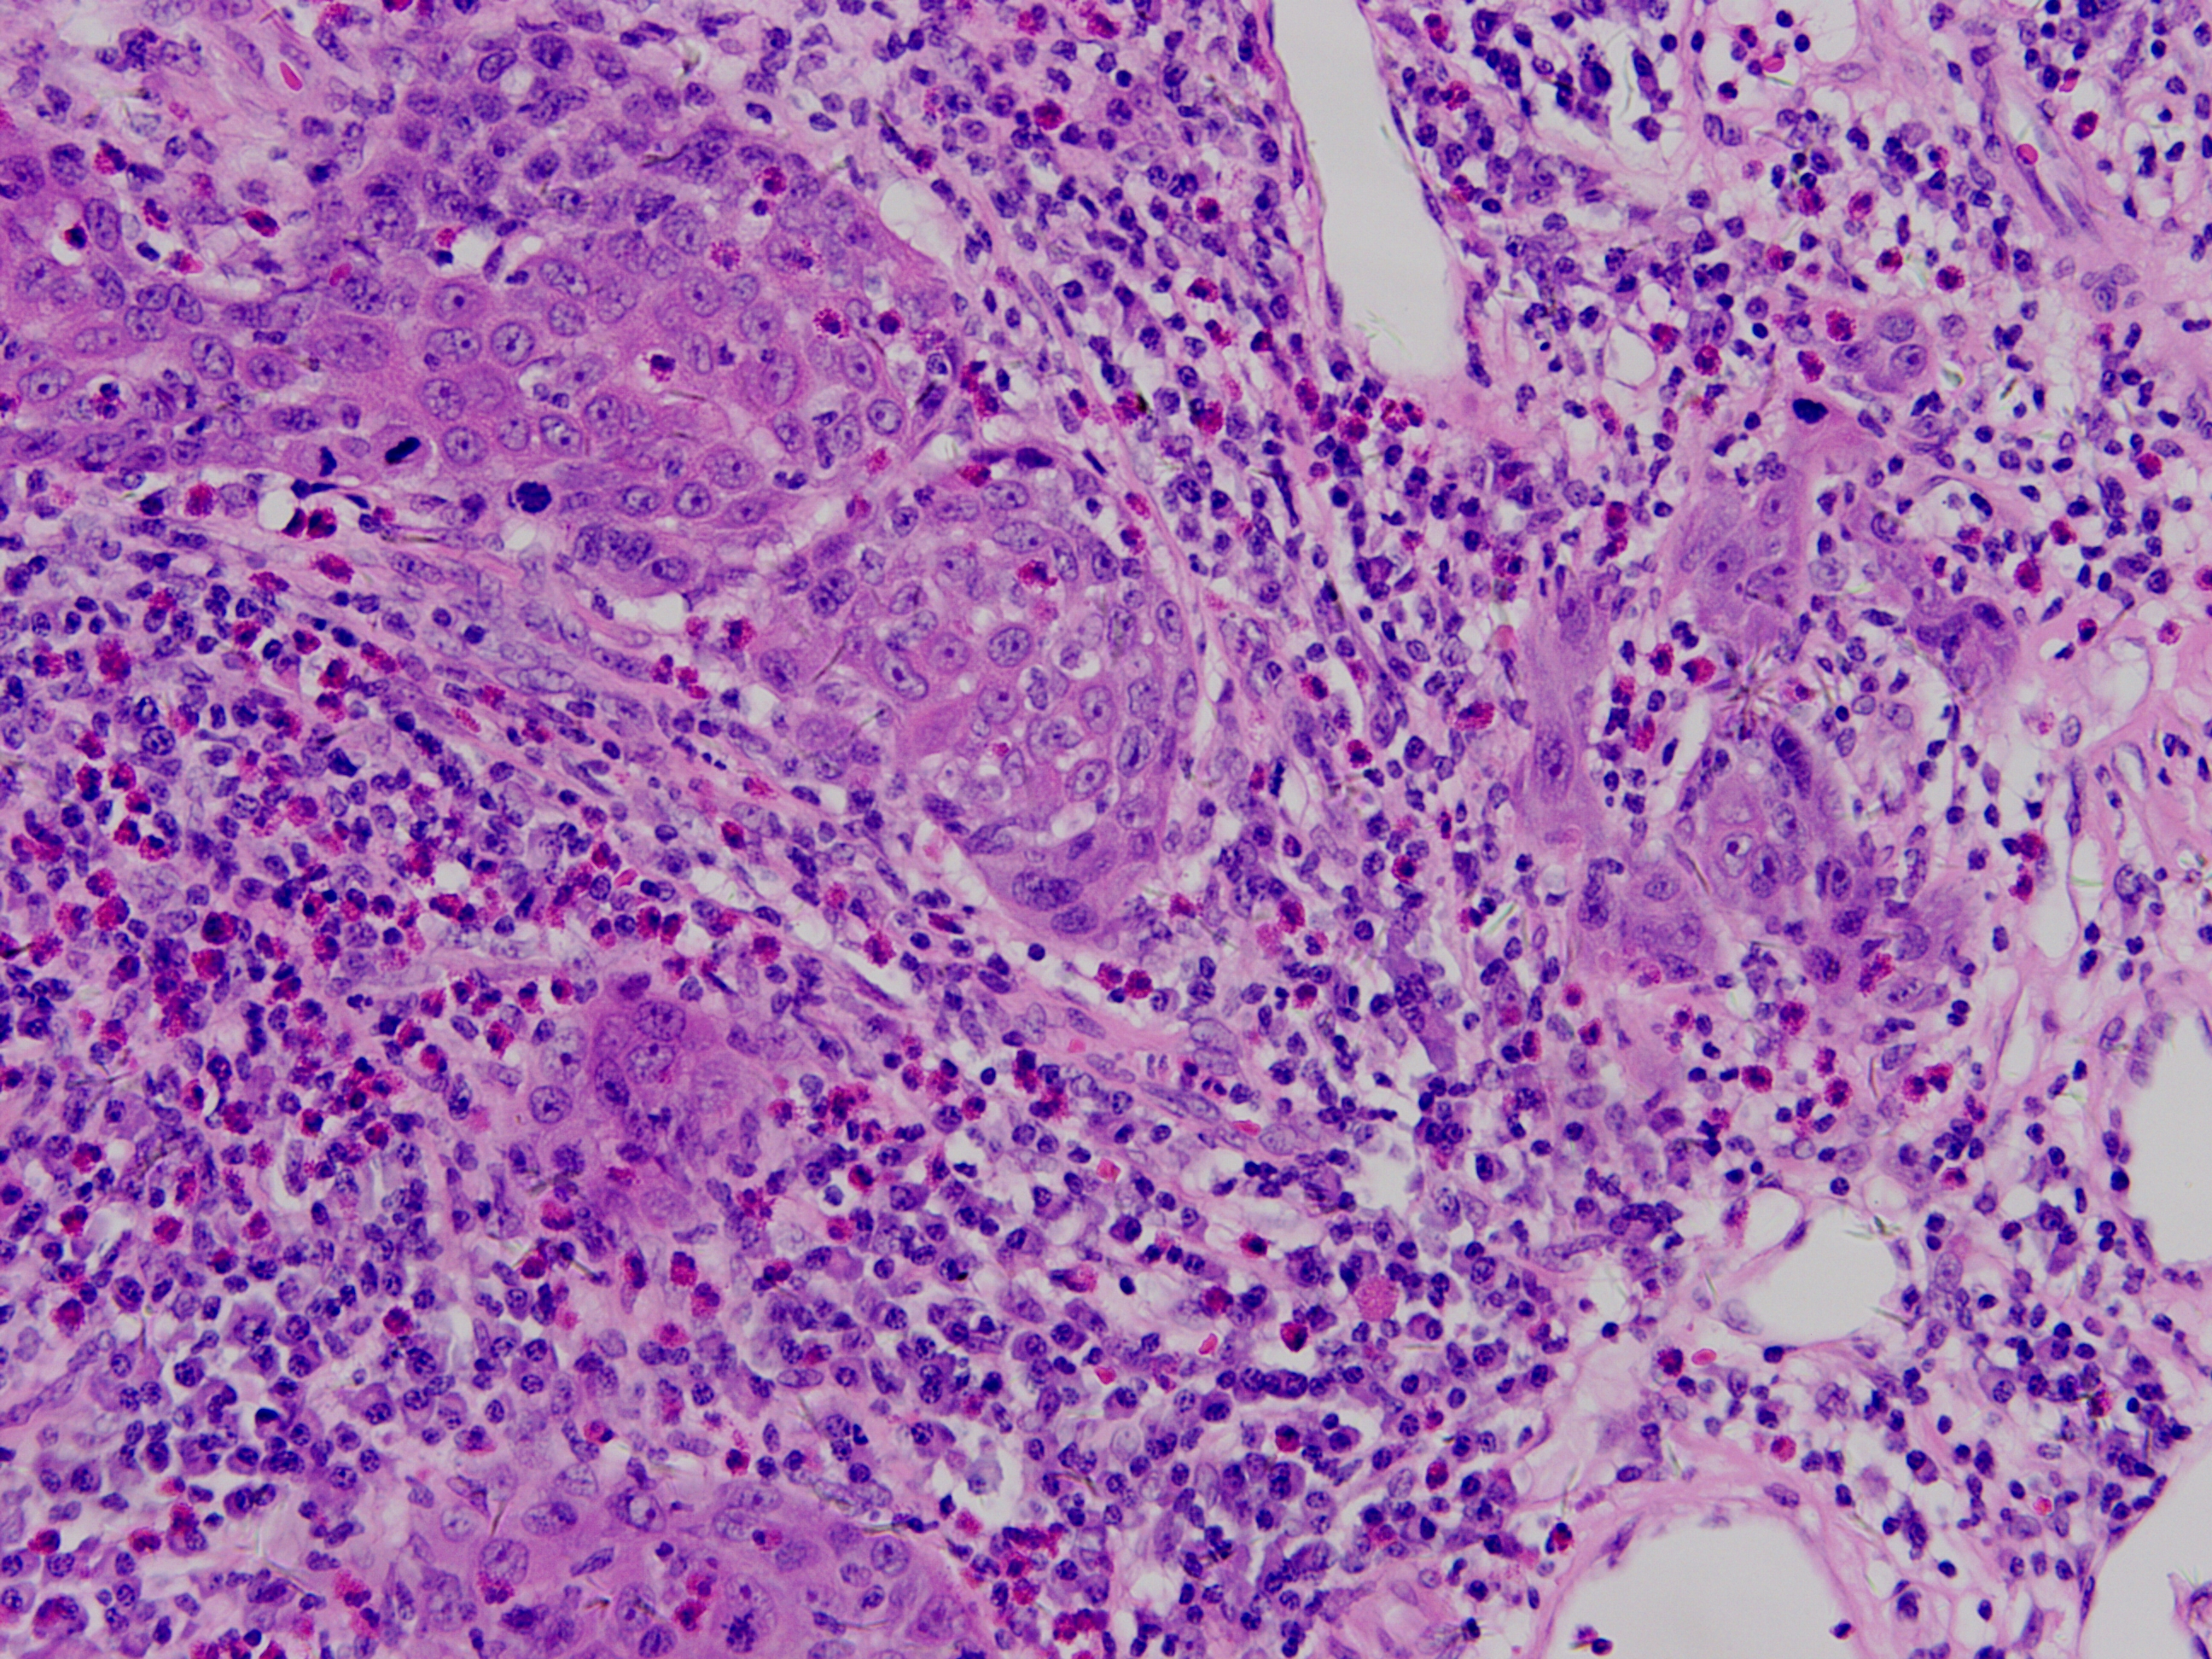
Image 1: H&E stain, original magnification x200.
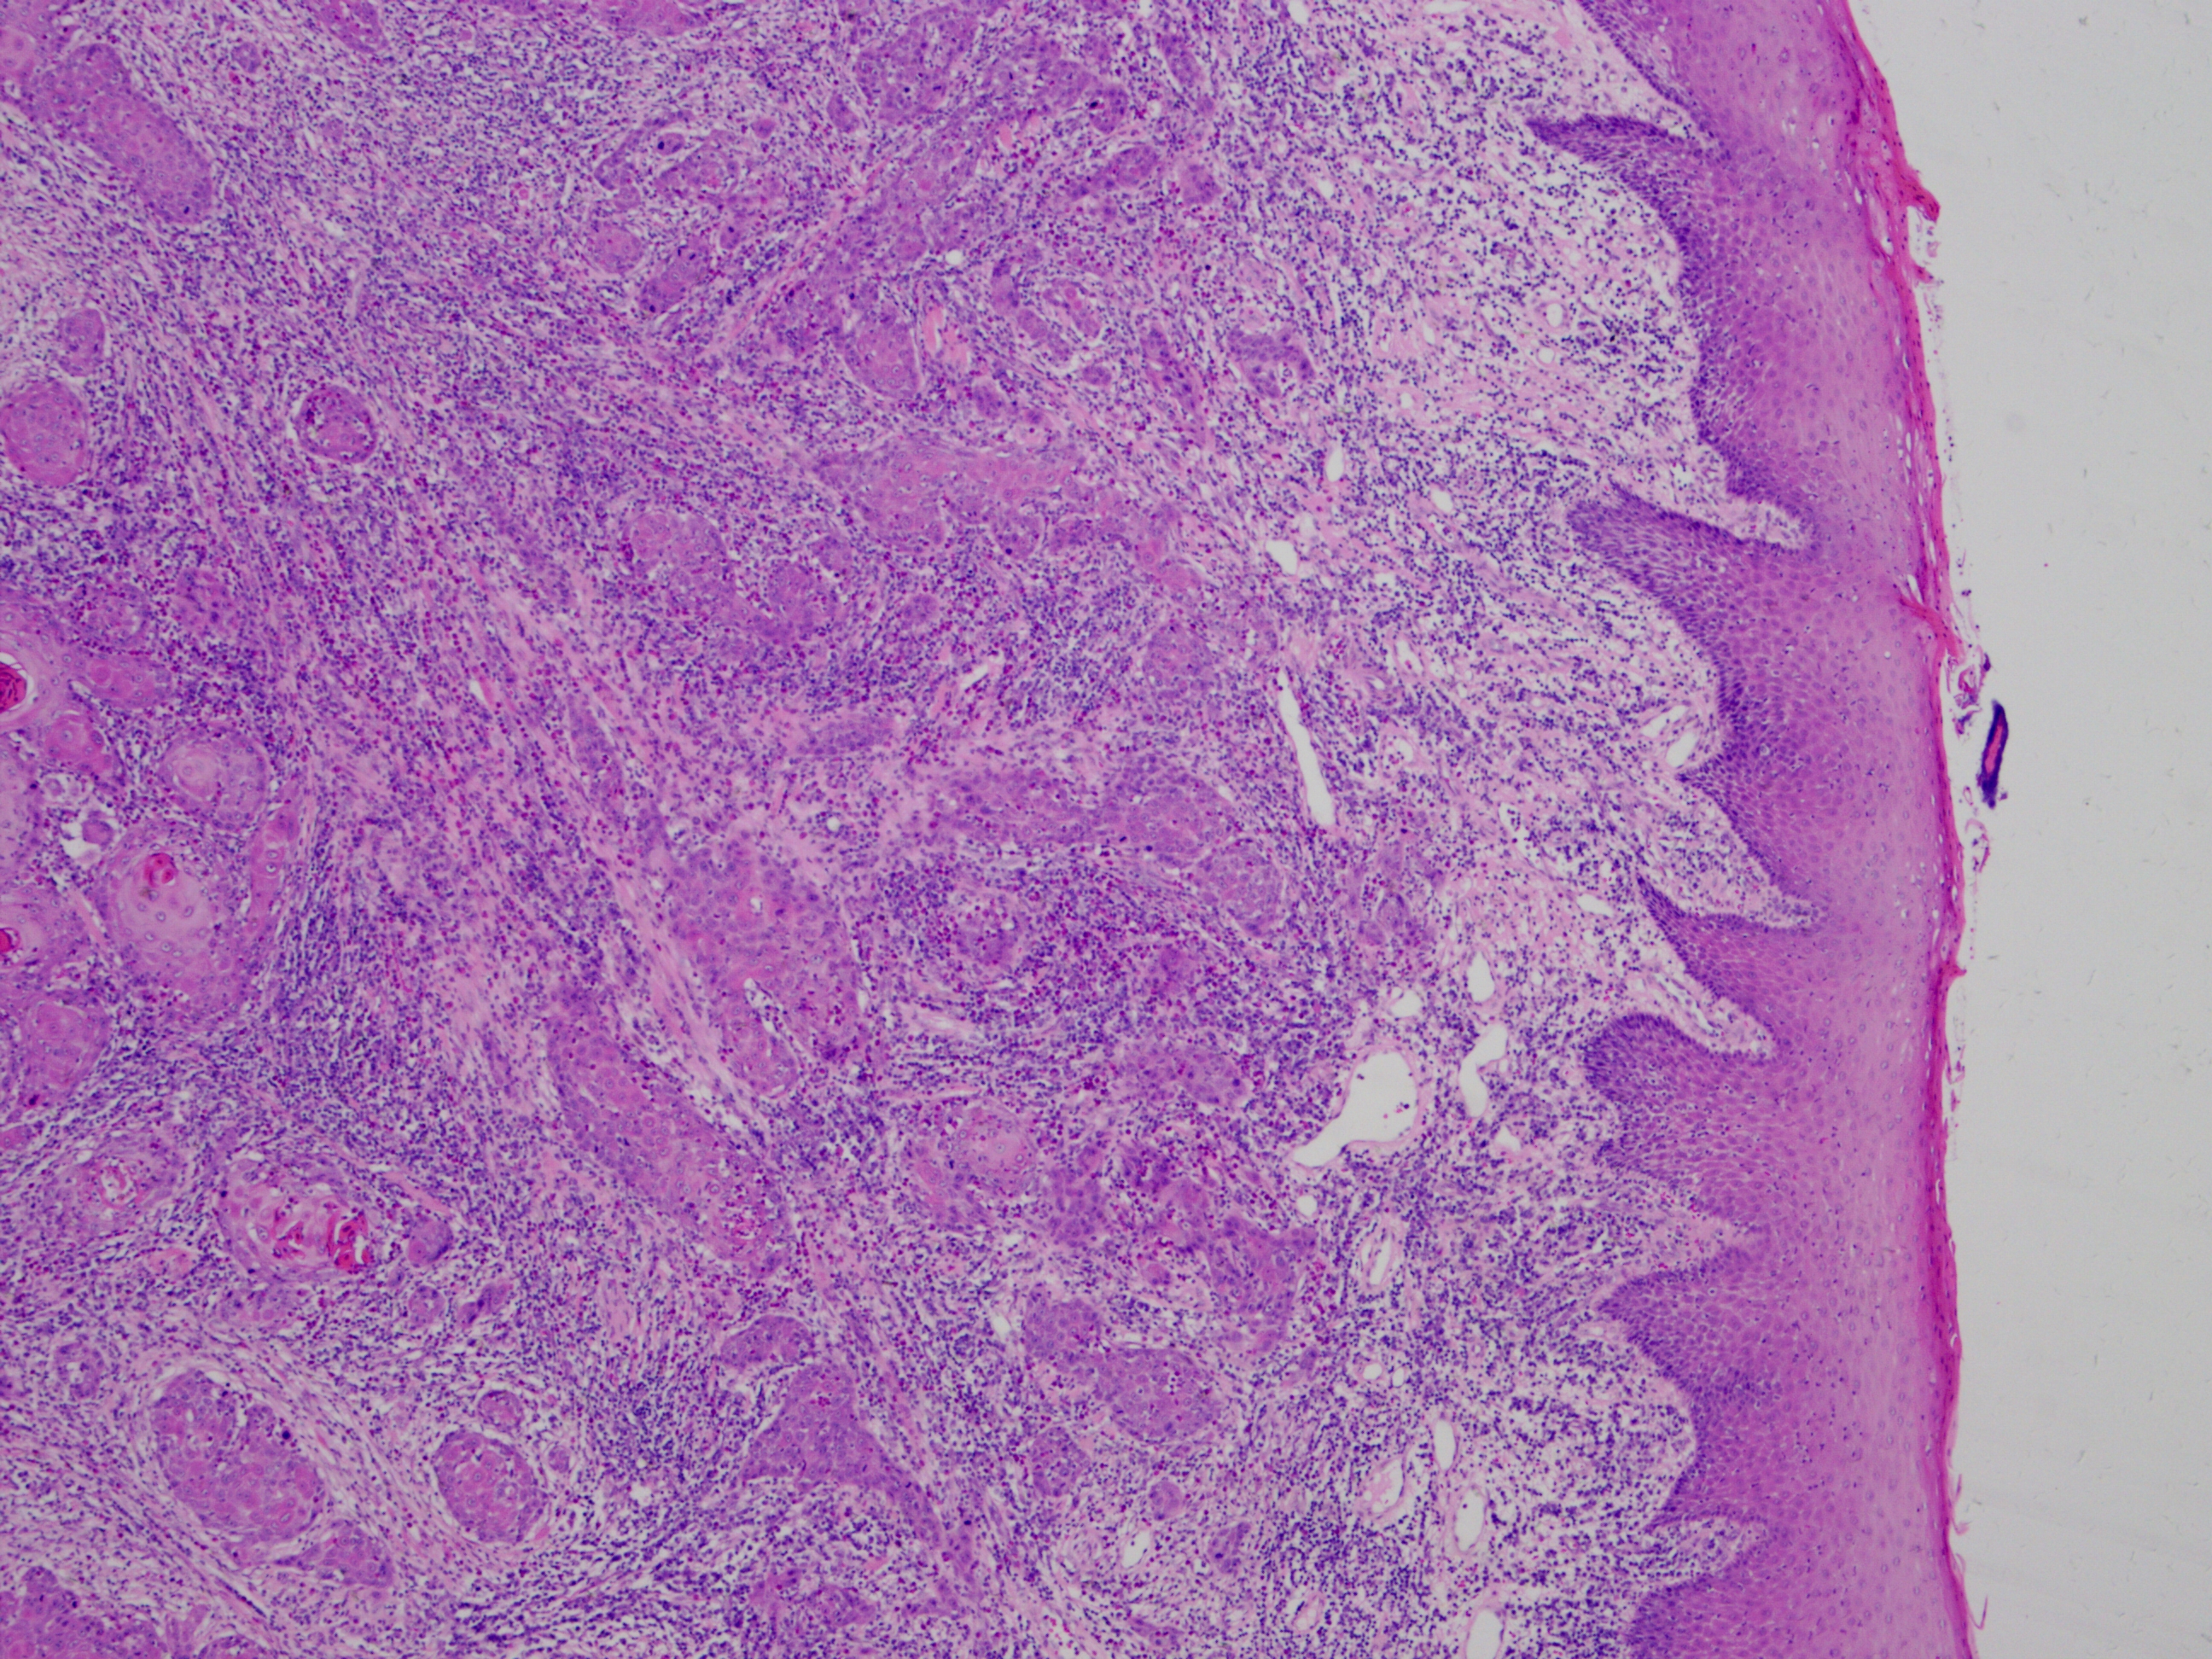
Image 2: H&E stain, original magnification x40.
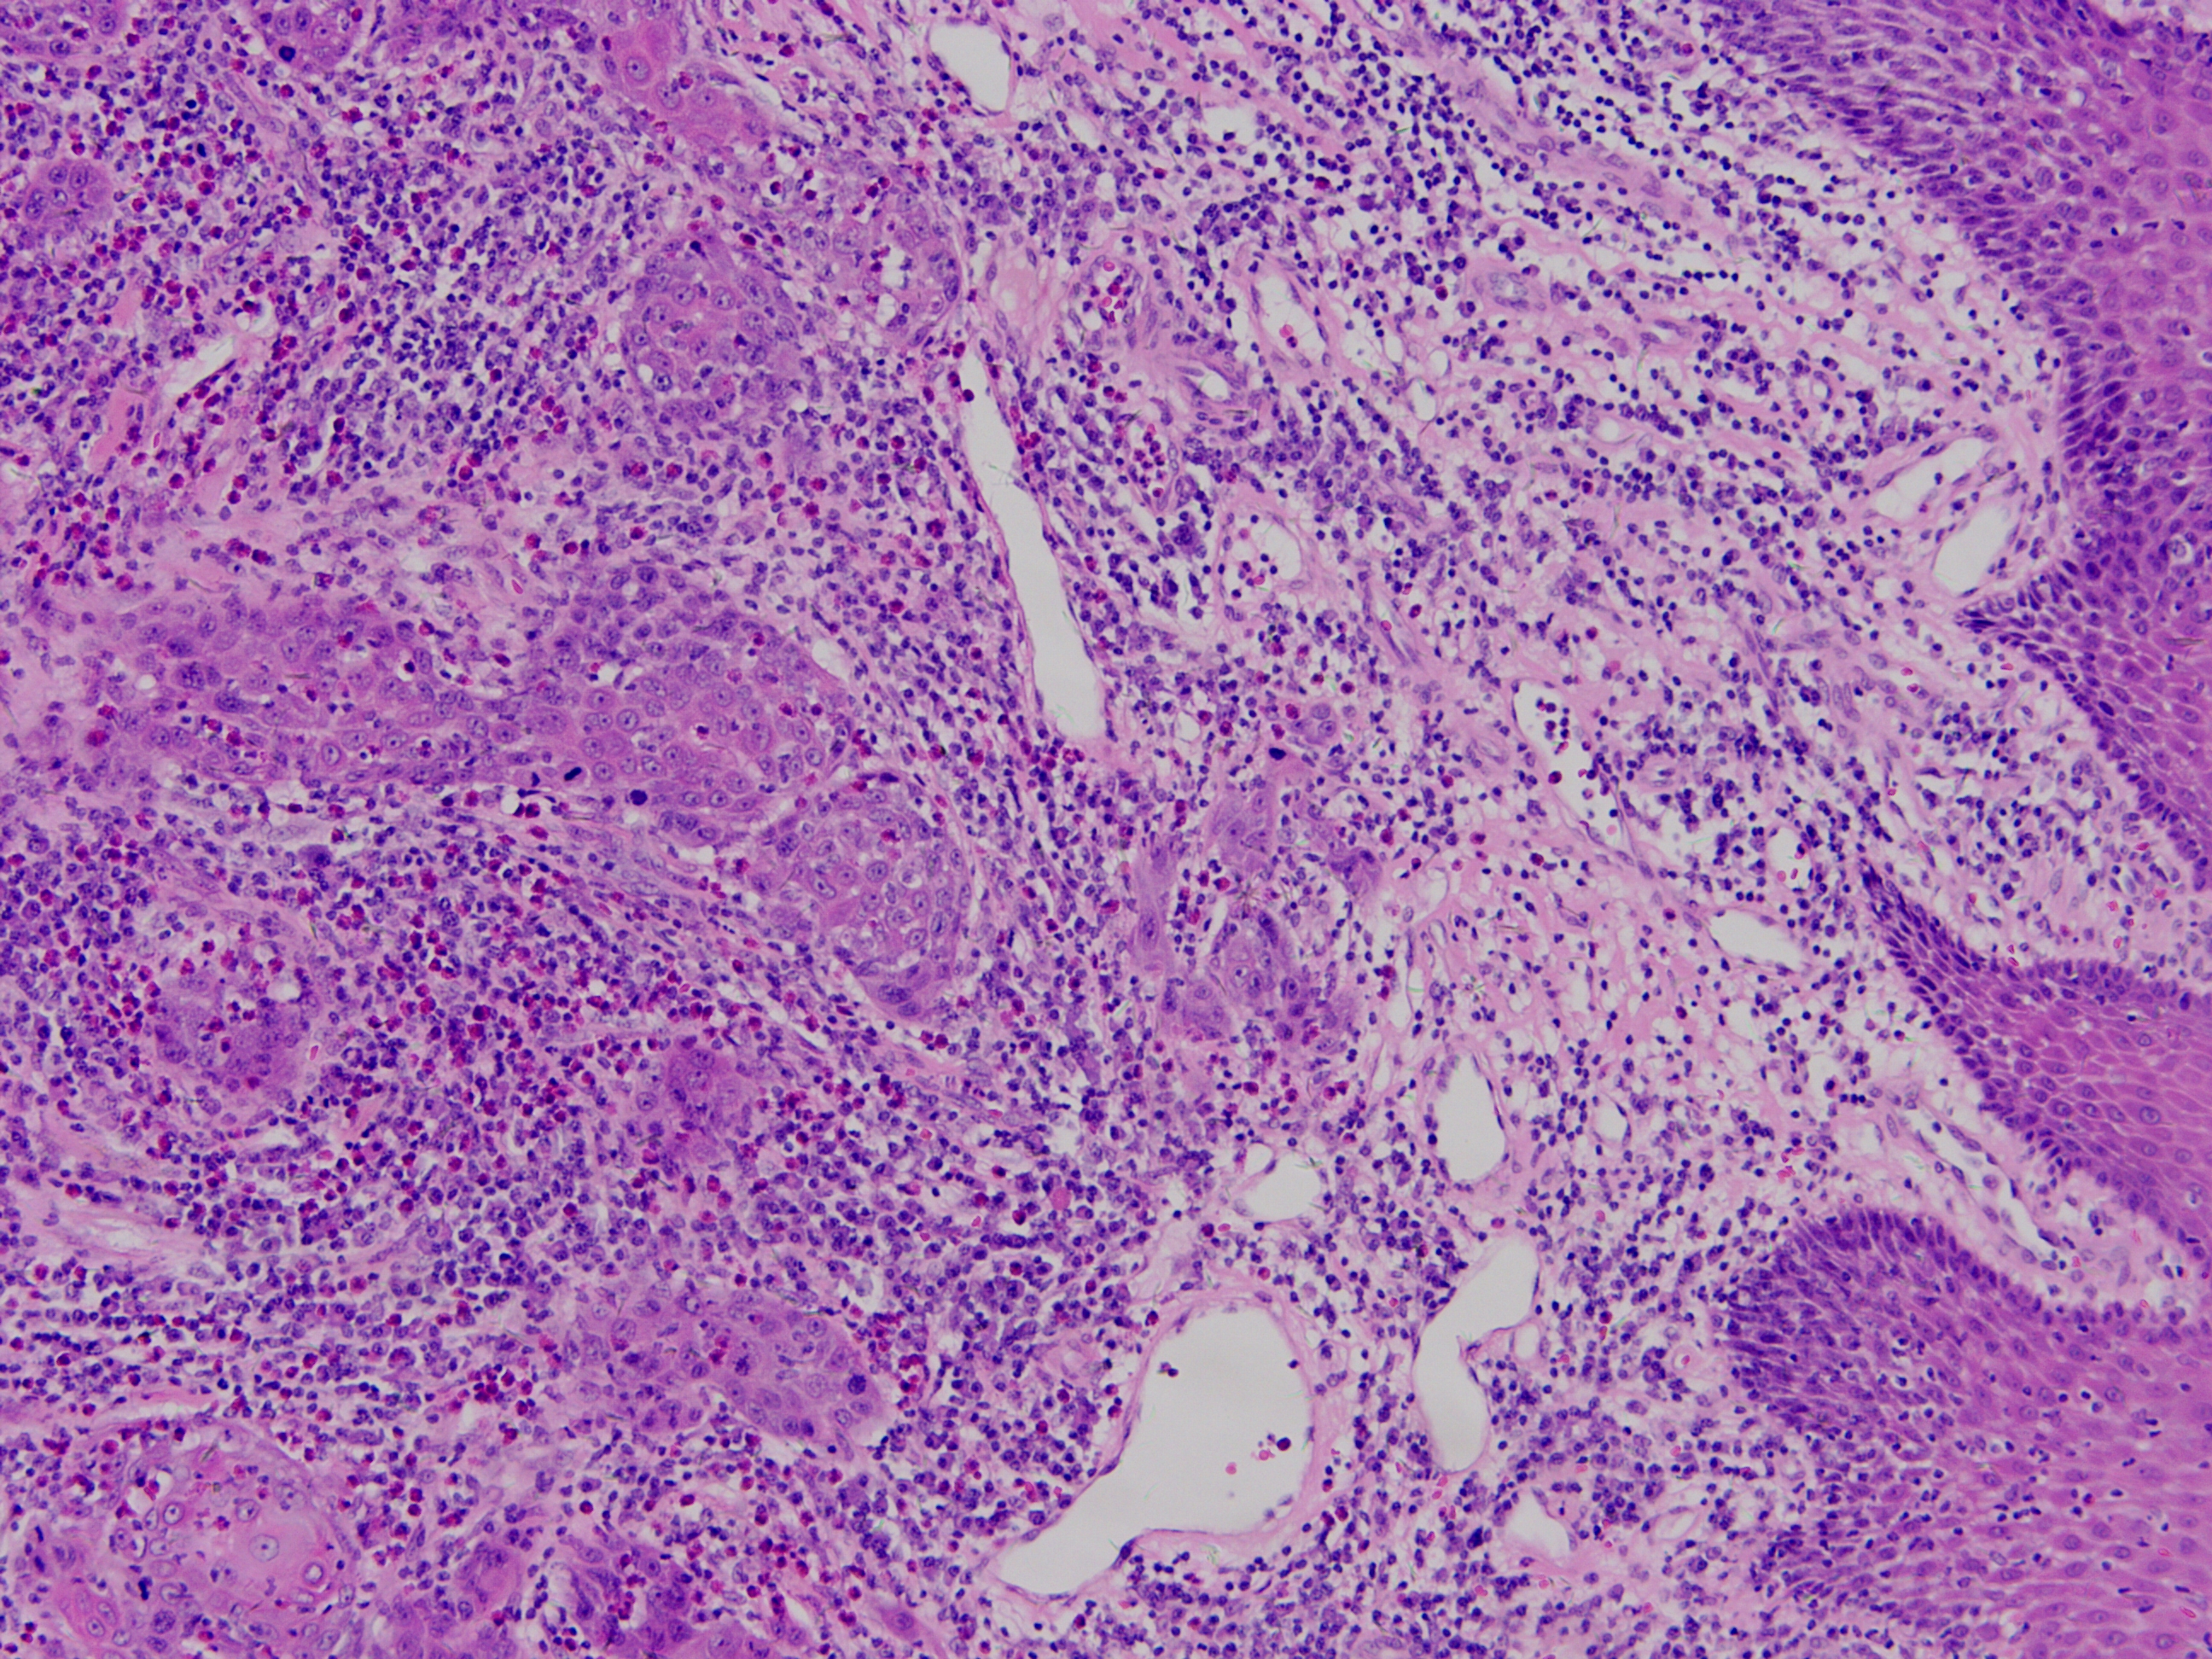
Image 3: H&E stain, original magnification x100.
Hematoxylin and eosin section from the tongue, with the lesion photographed through the microscope.
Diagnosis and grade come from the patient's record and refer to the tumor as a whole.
Pathology gave a diagnosis of oral squamous cell carcinoma, well differentiated.